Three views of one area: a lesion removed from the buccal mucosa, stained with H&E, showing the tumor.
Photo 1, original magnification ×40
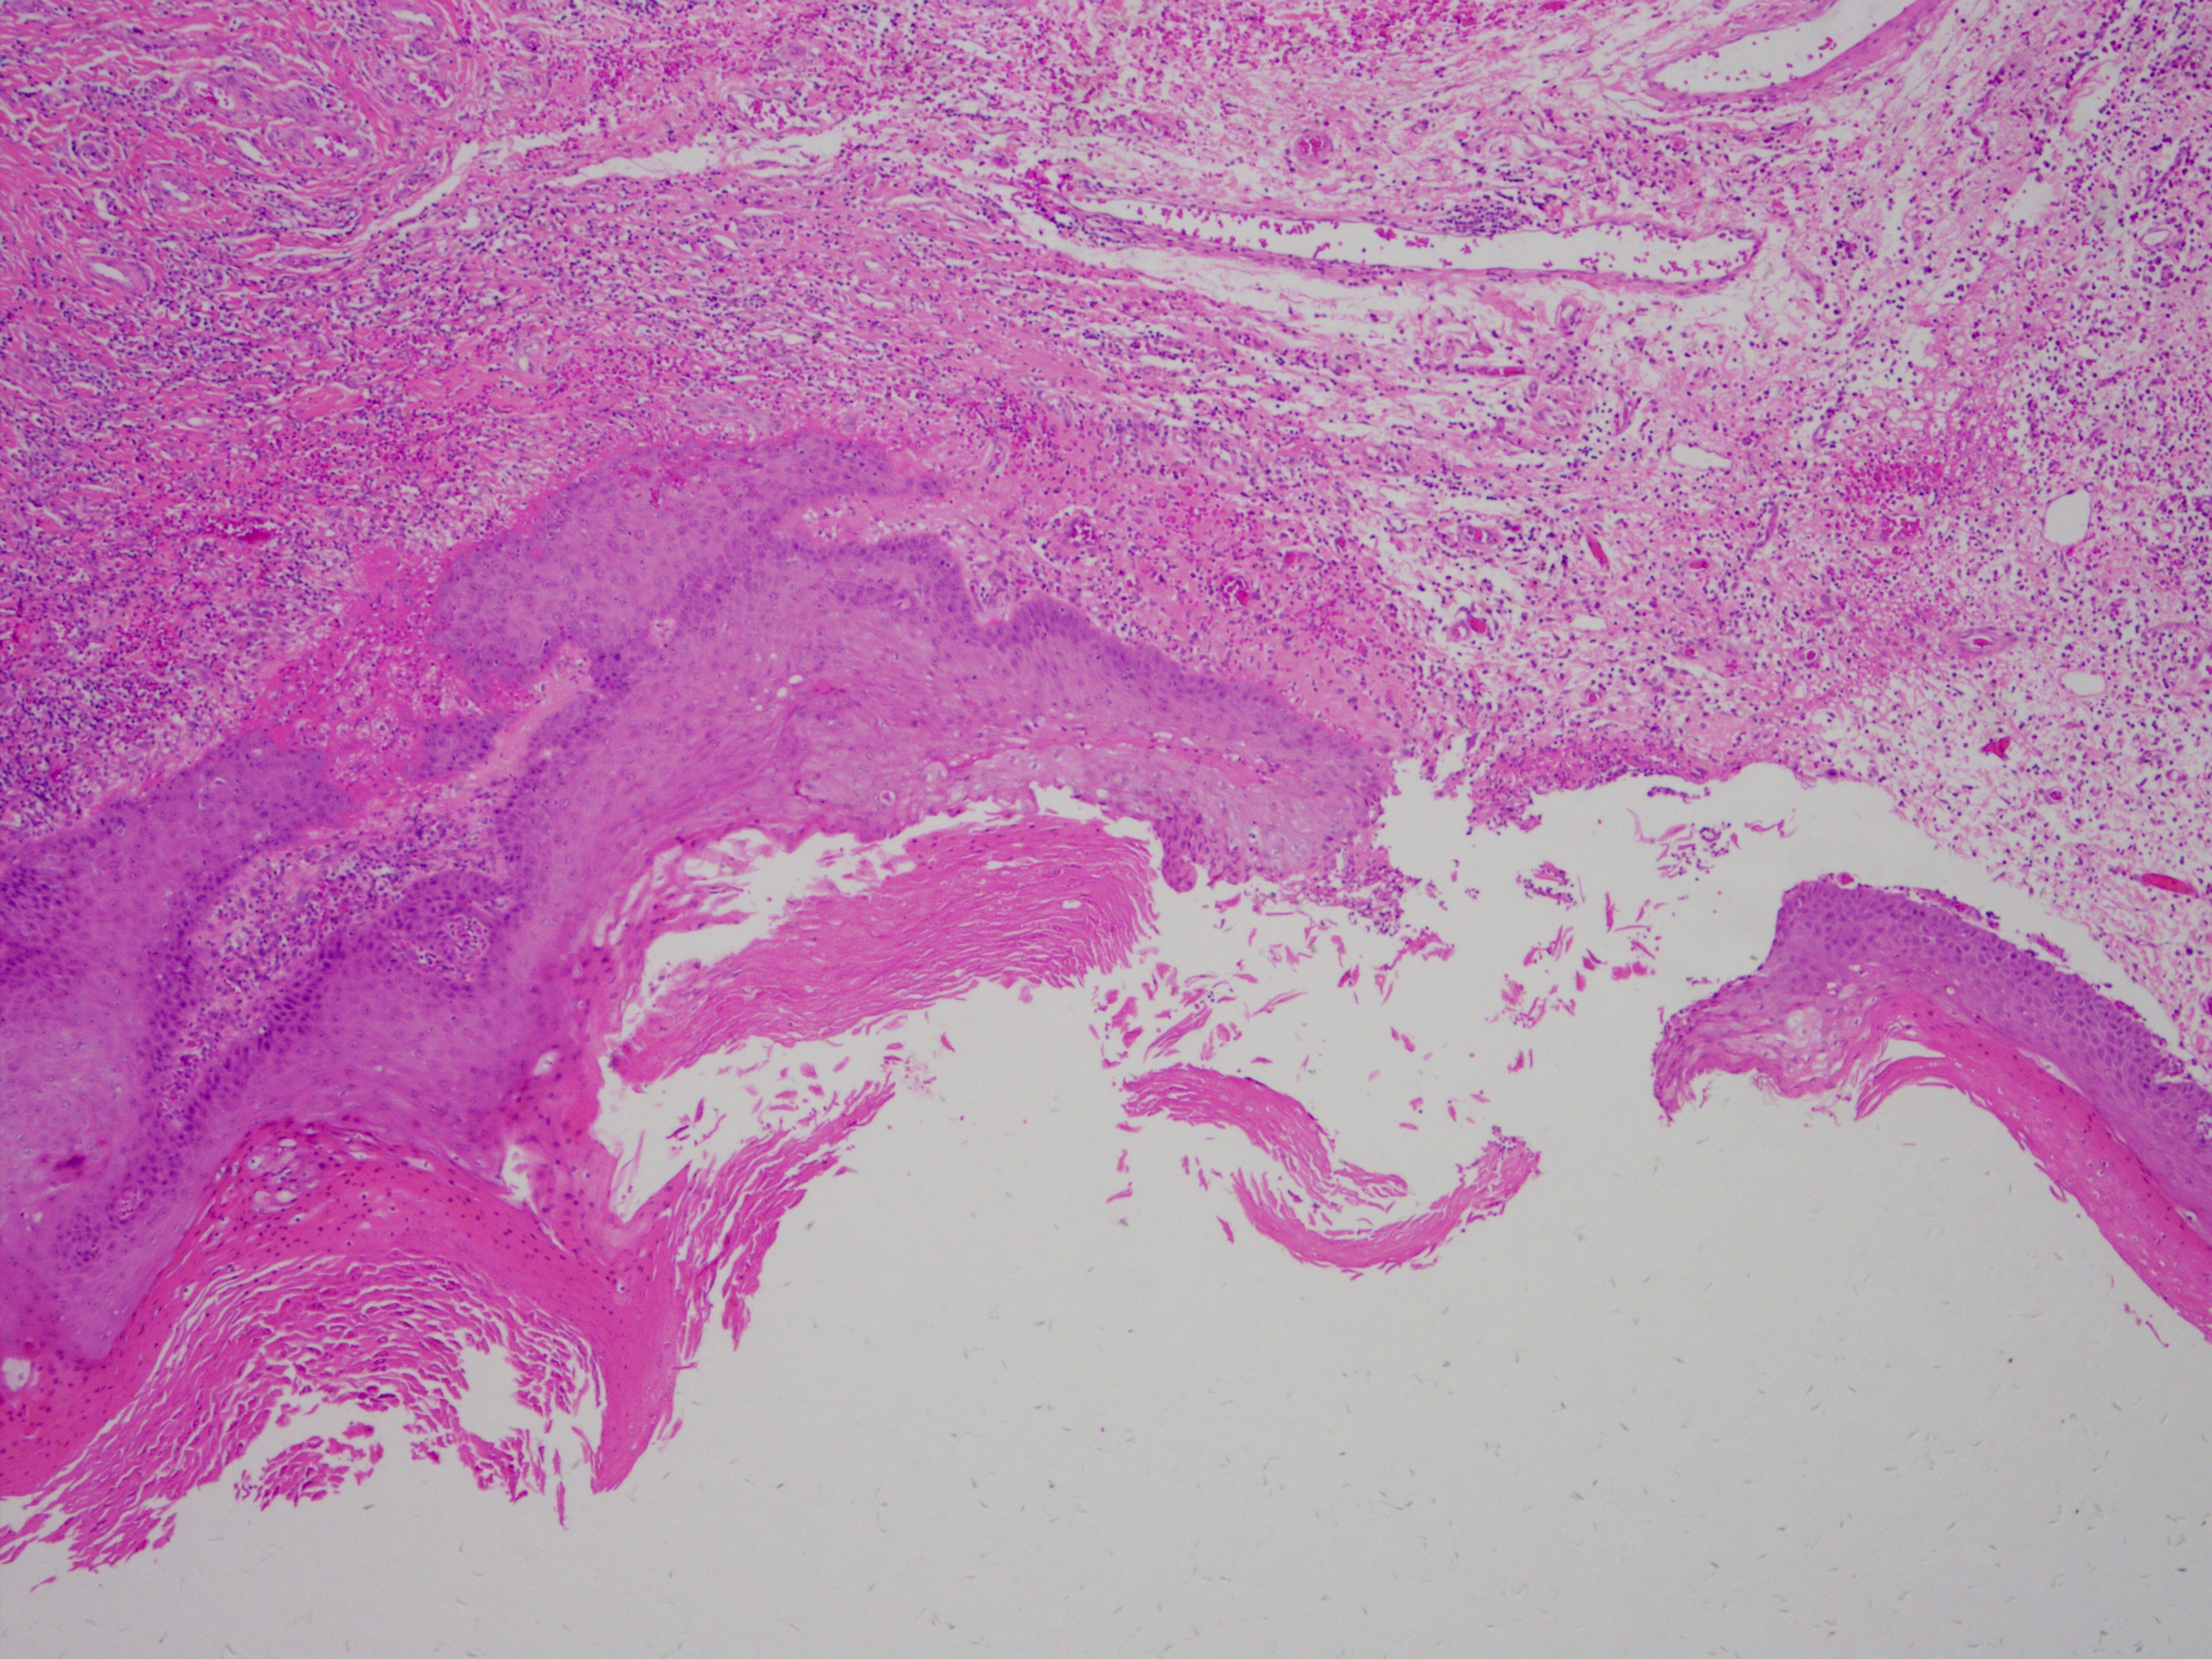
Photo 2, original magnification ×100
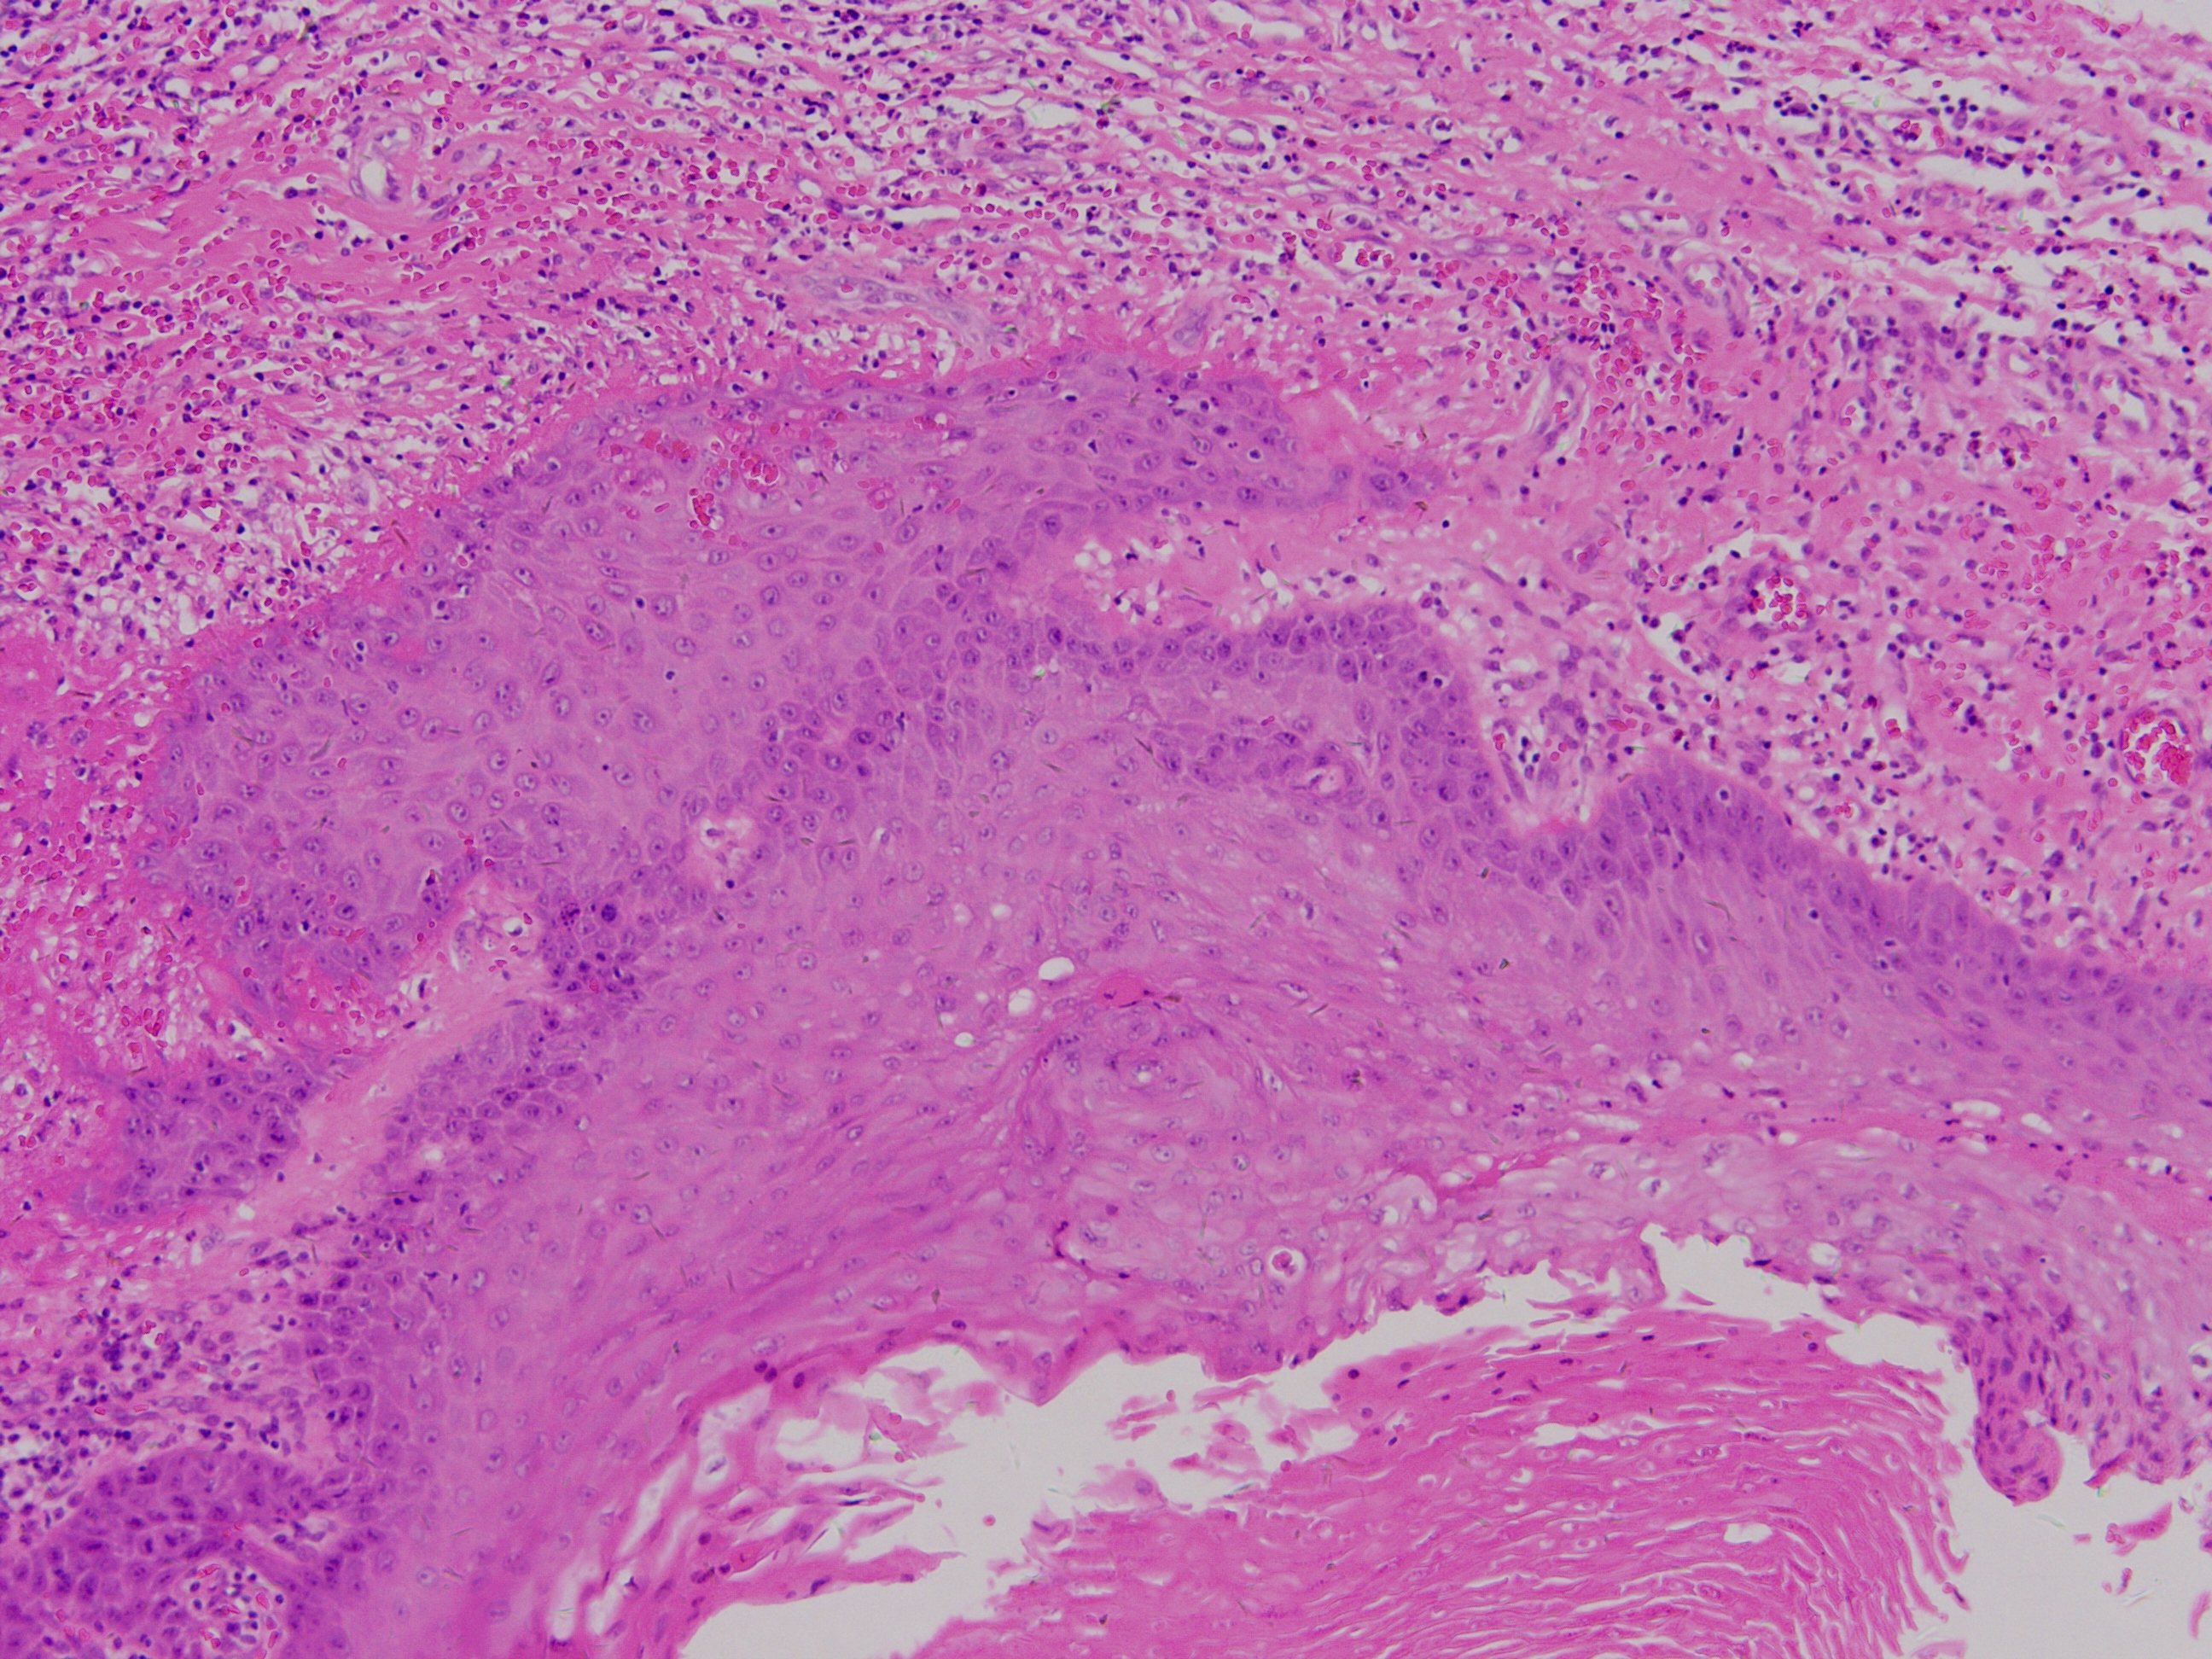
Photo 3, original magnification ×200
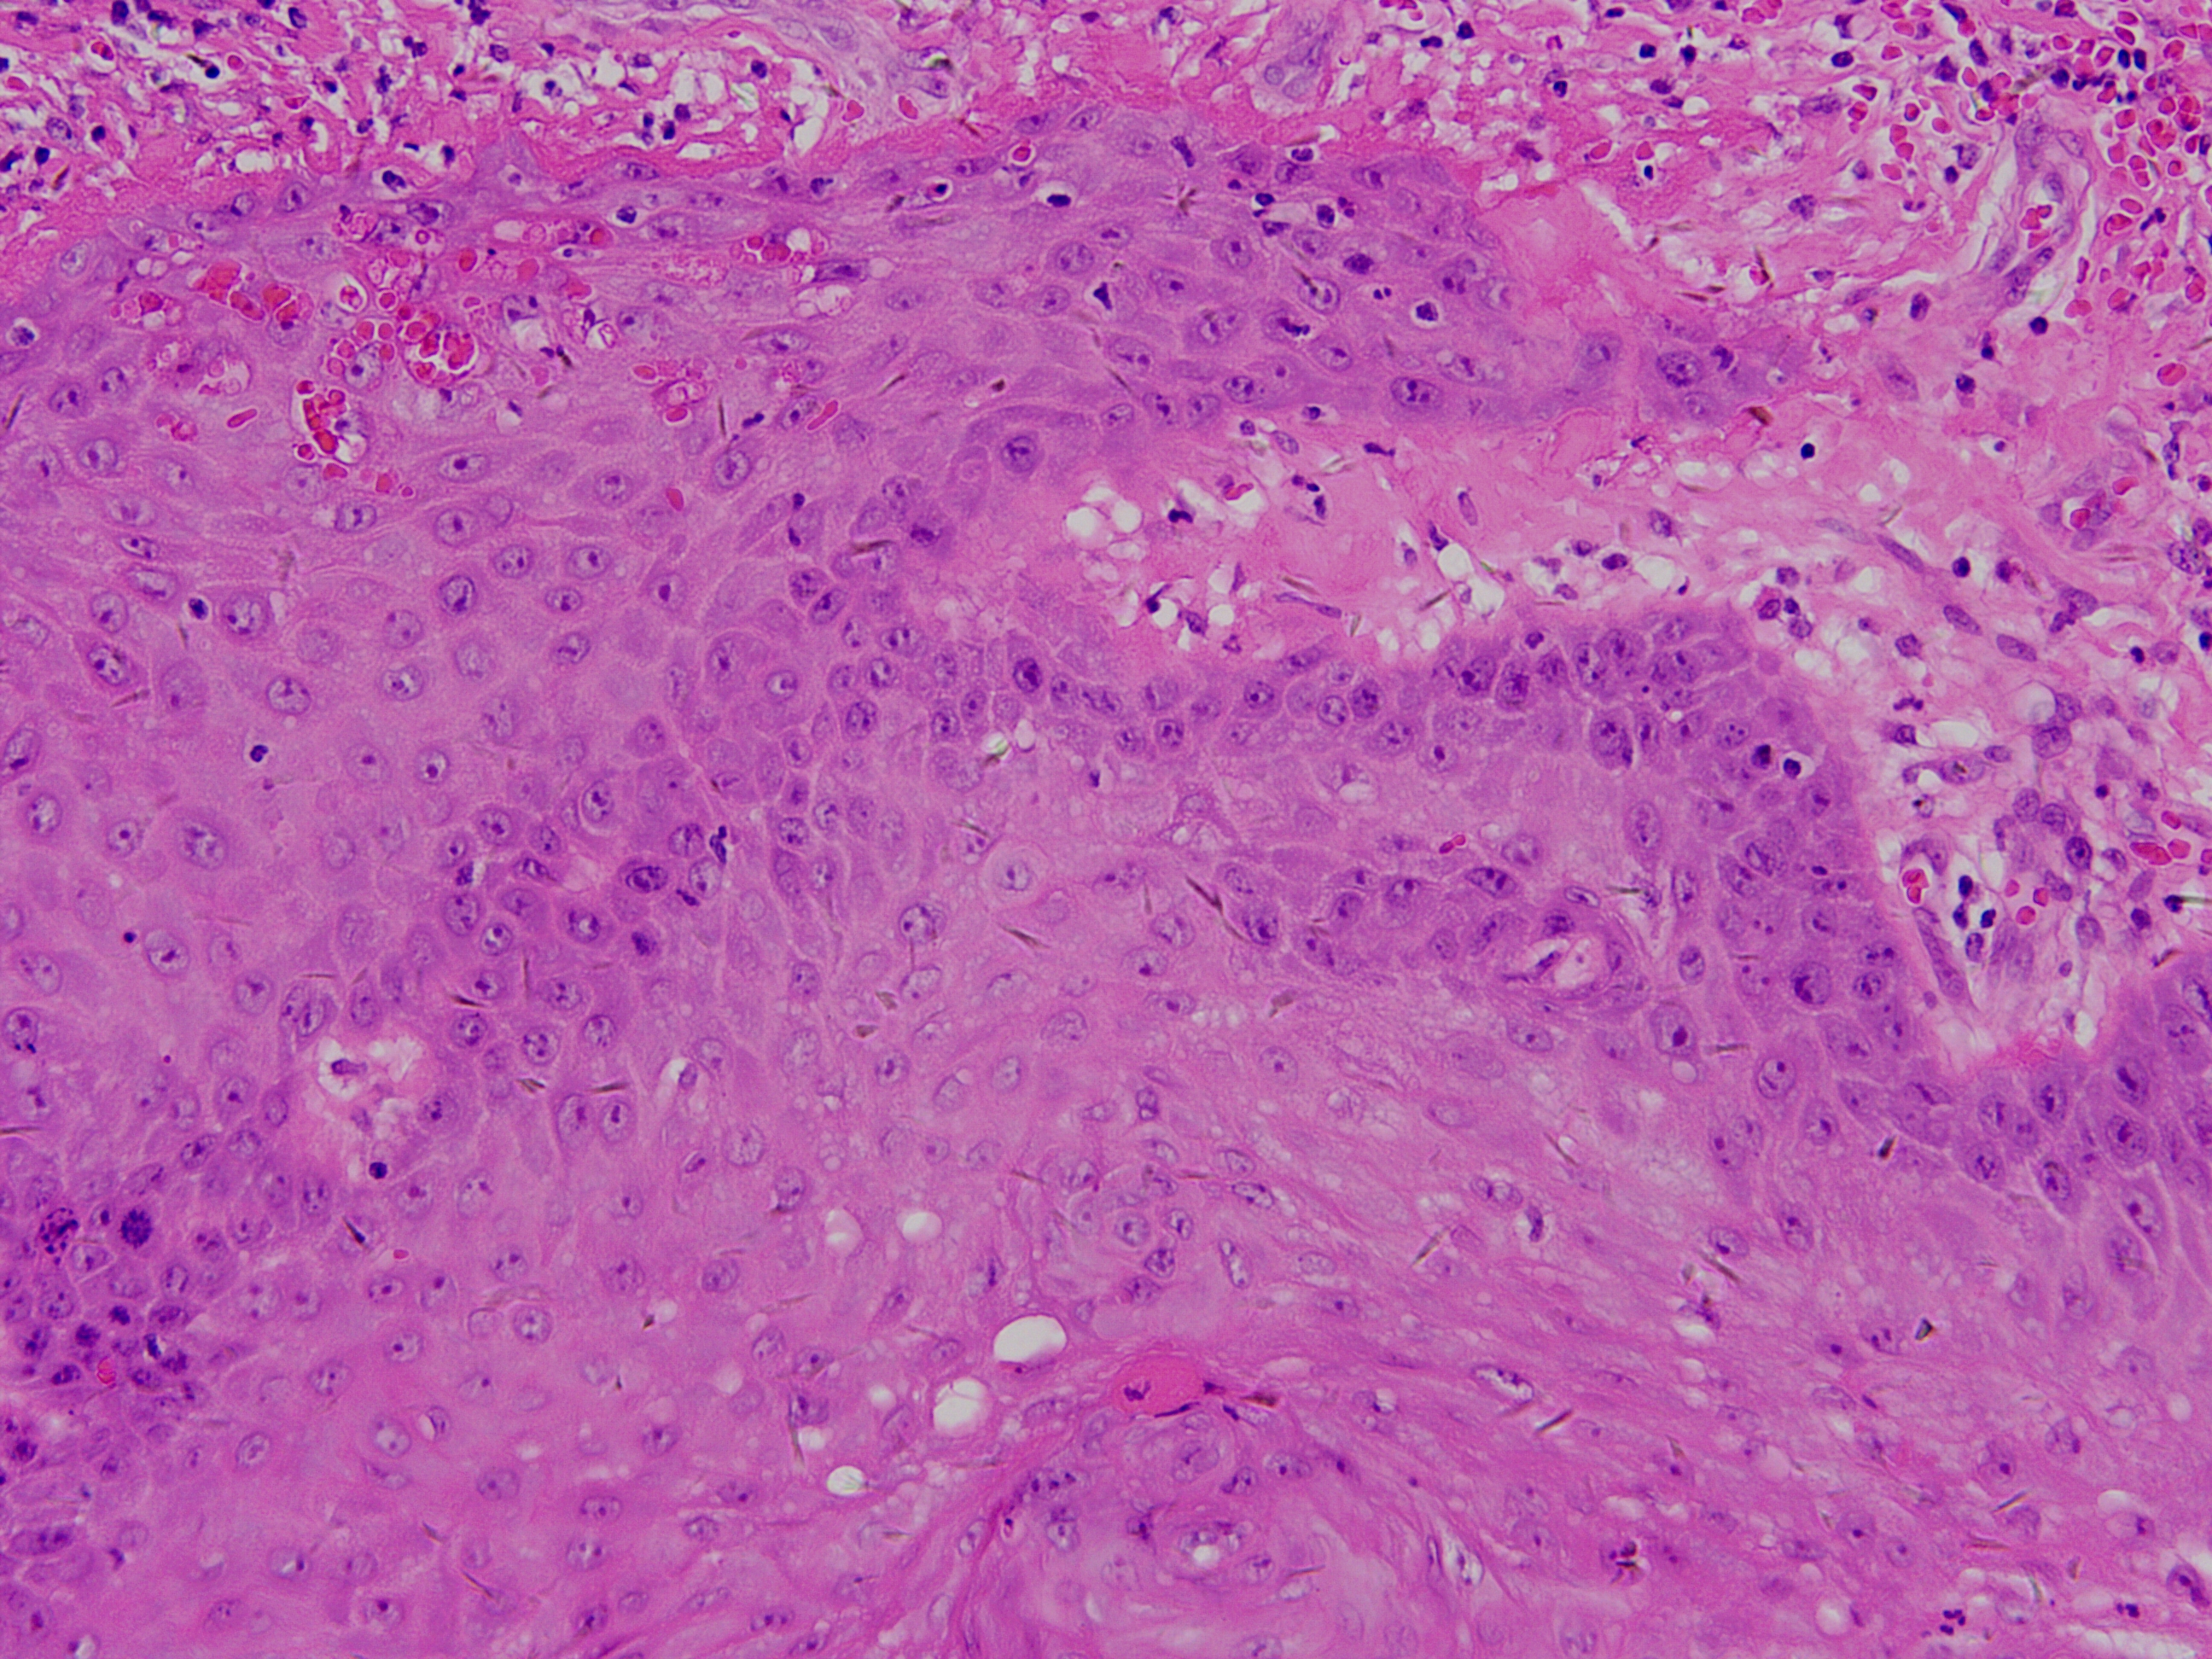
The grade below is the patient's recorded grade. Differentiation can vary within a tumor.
The tumor was diagnosed as oral squamous cell carcinoma, well differentiated.